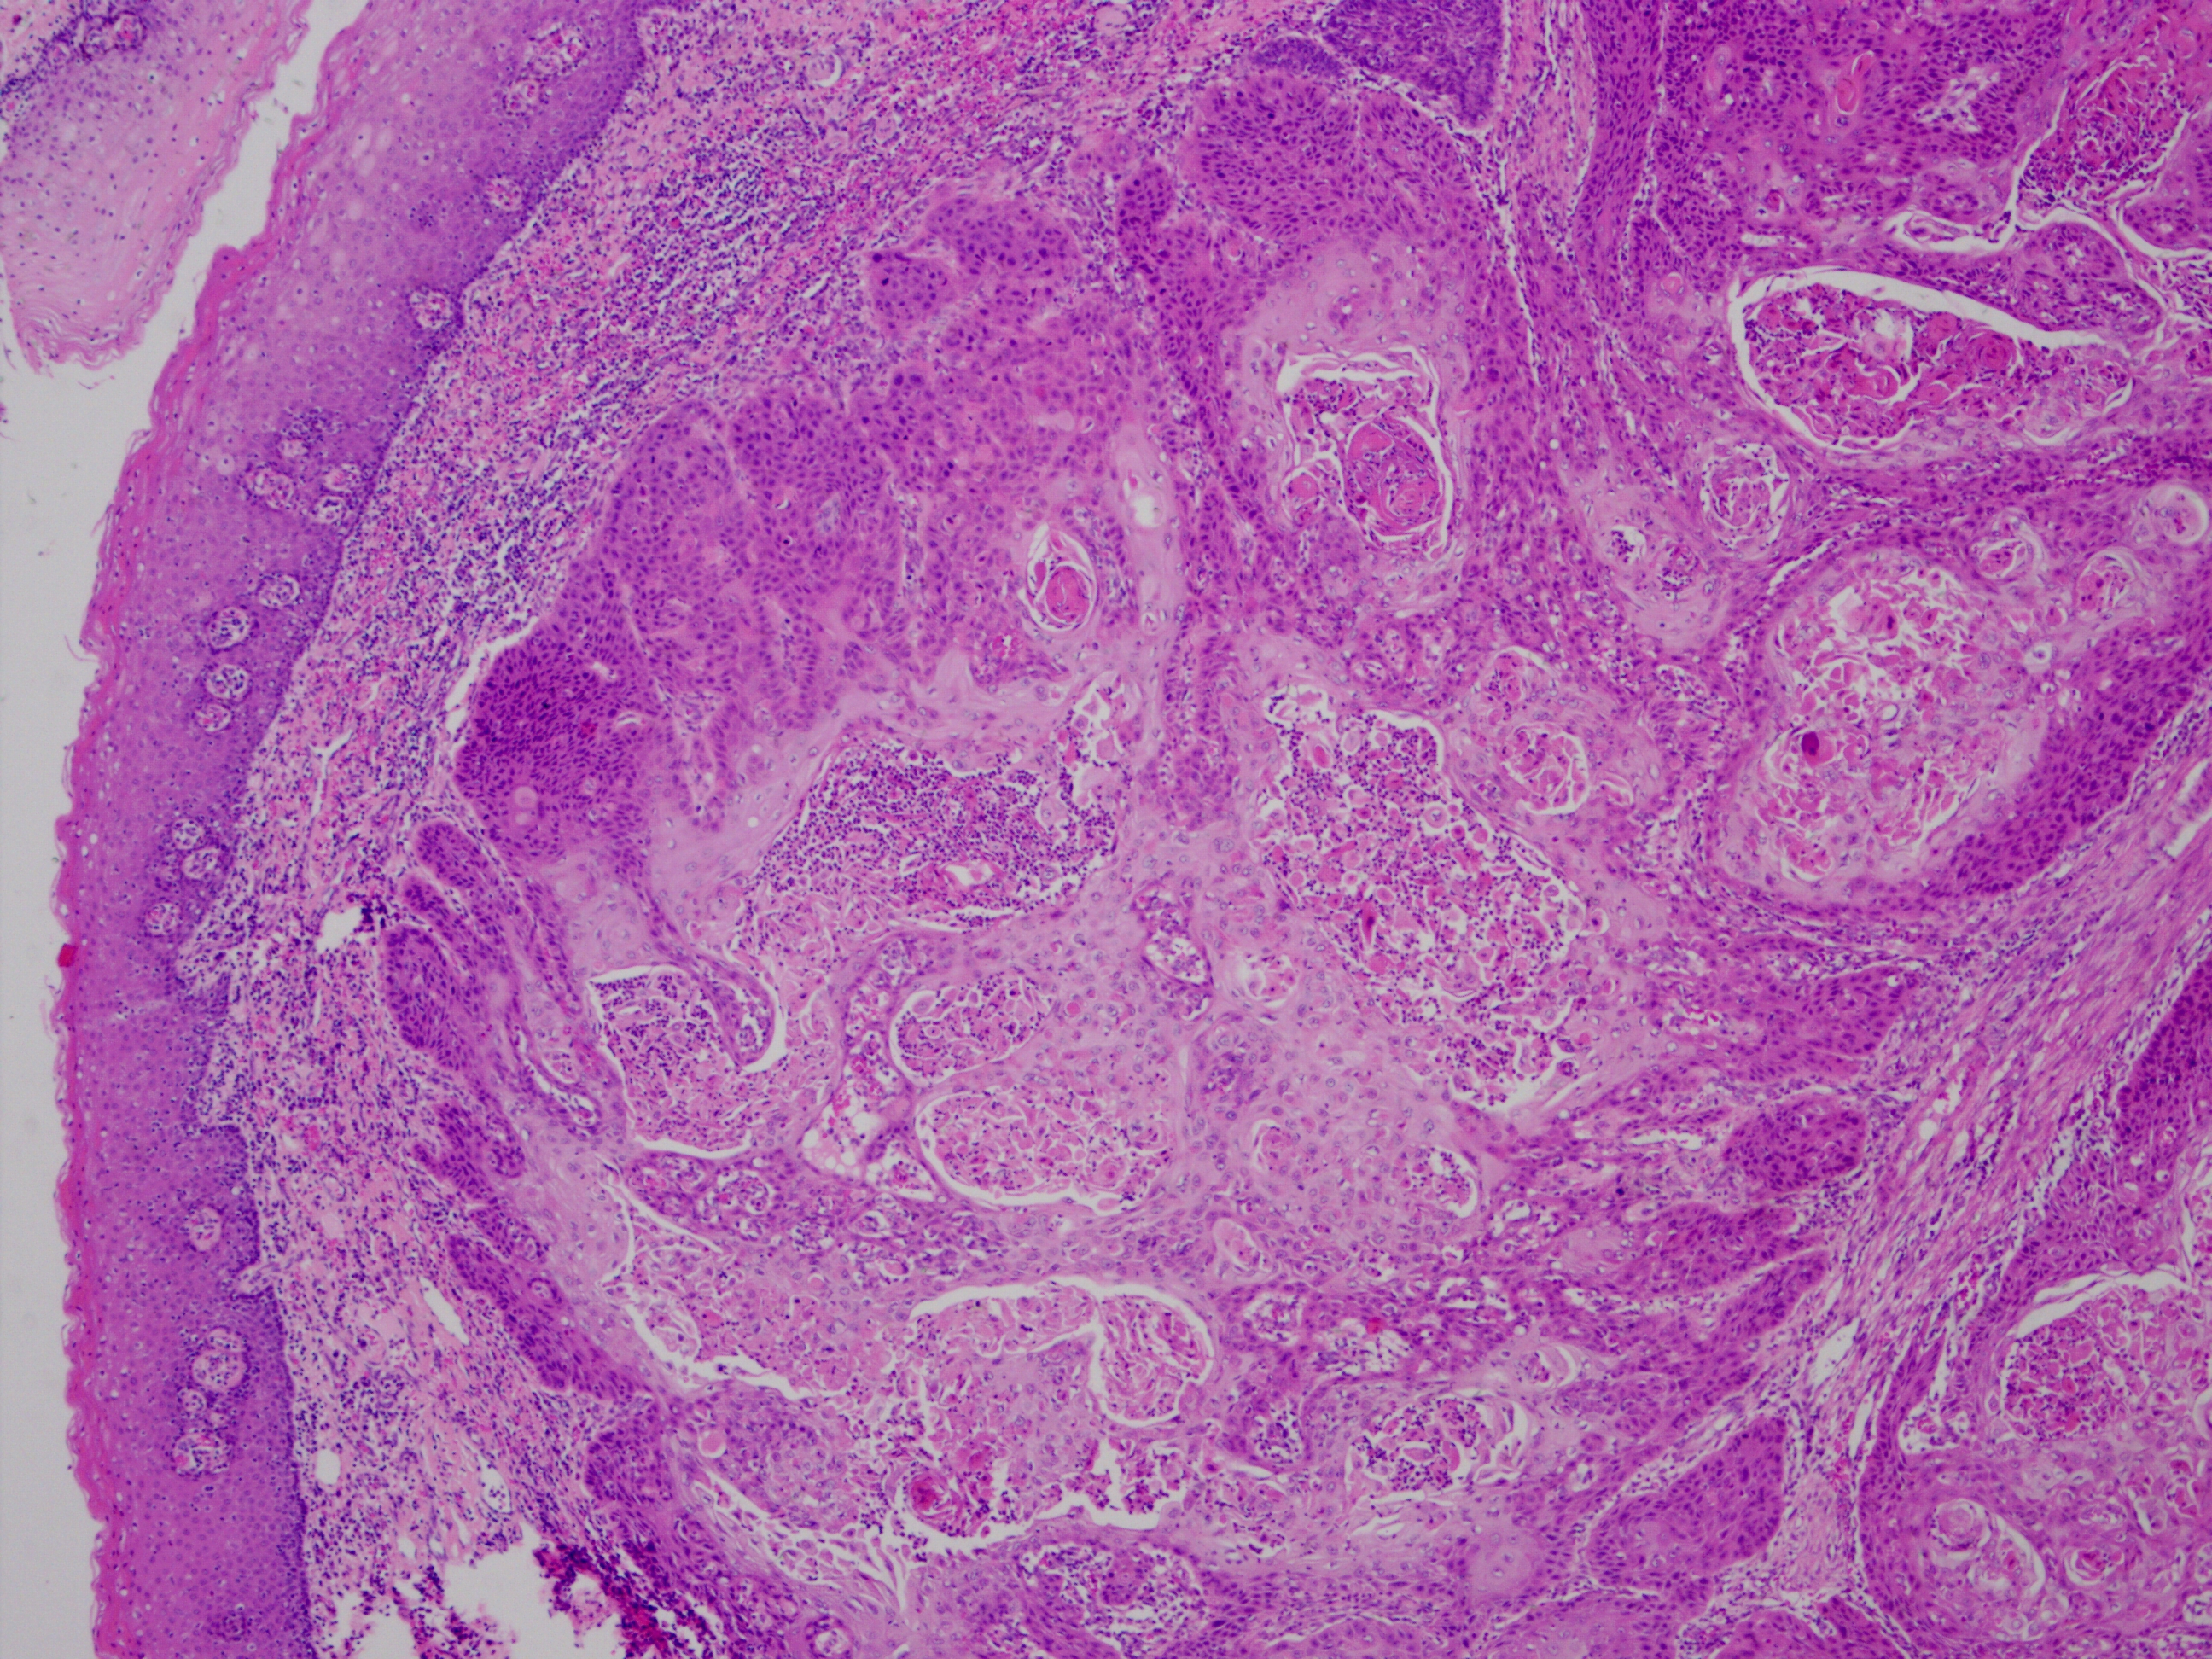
Above: 4x objective.
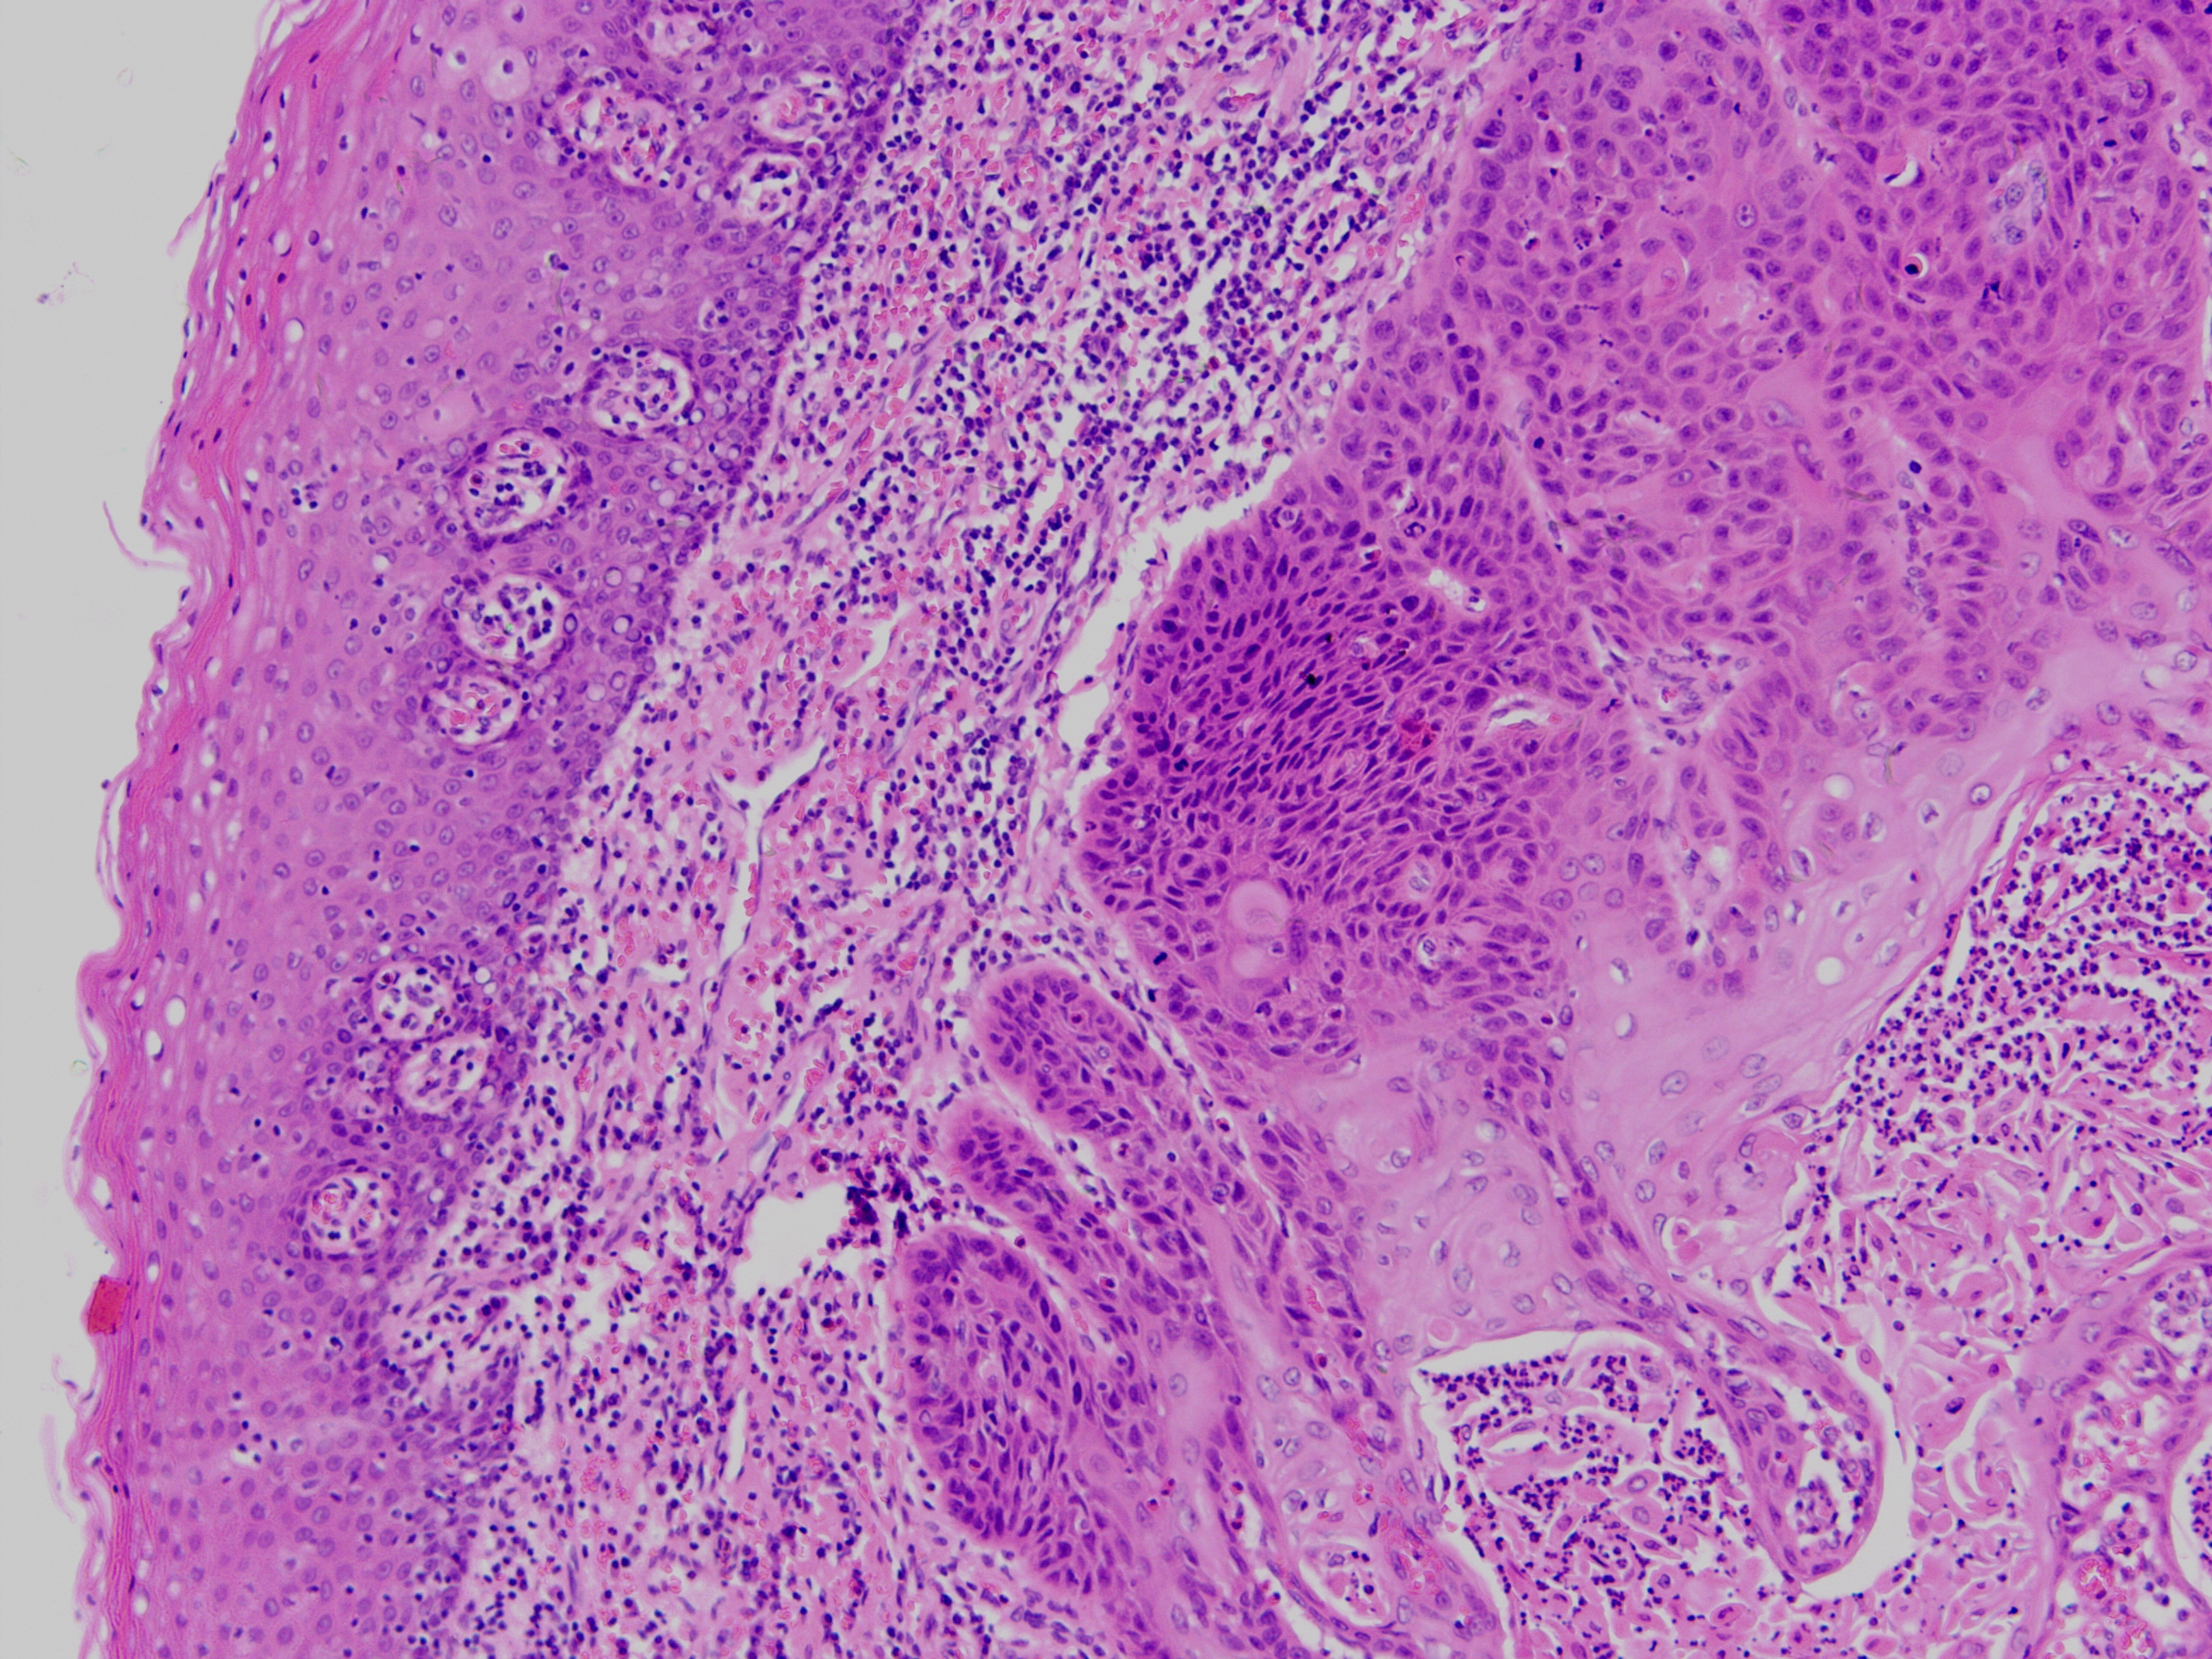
Above: 10x objective.
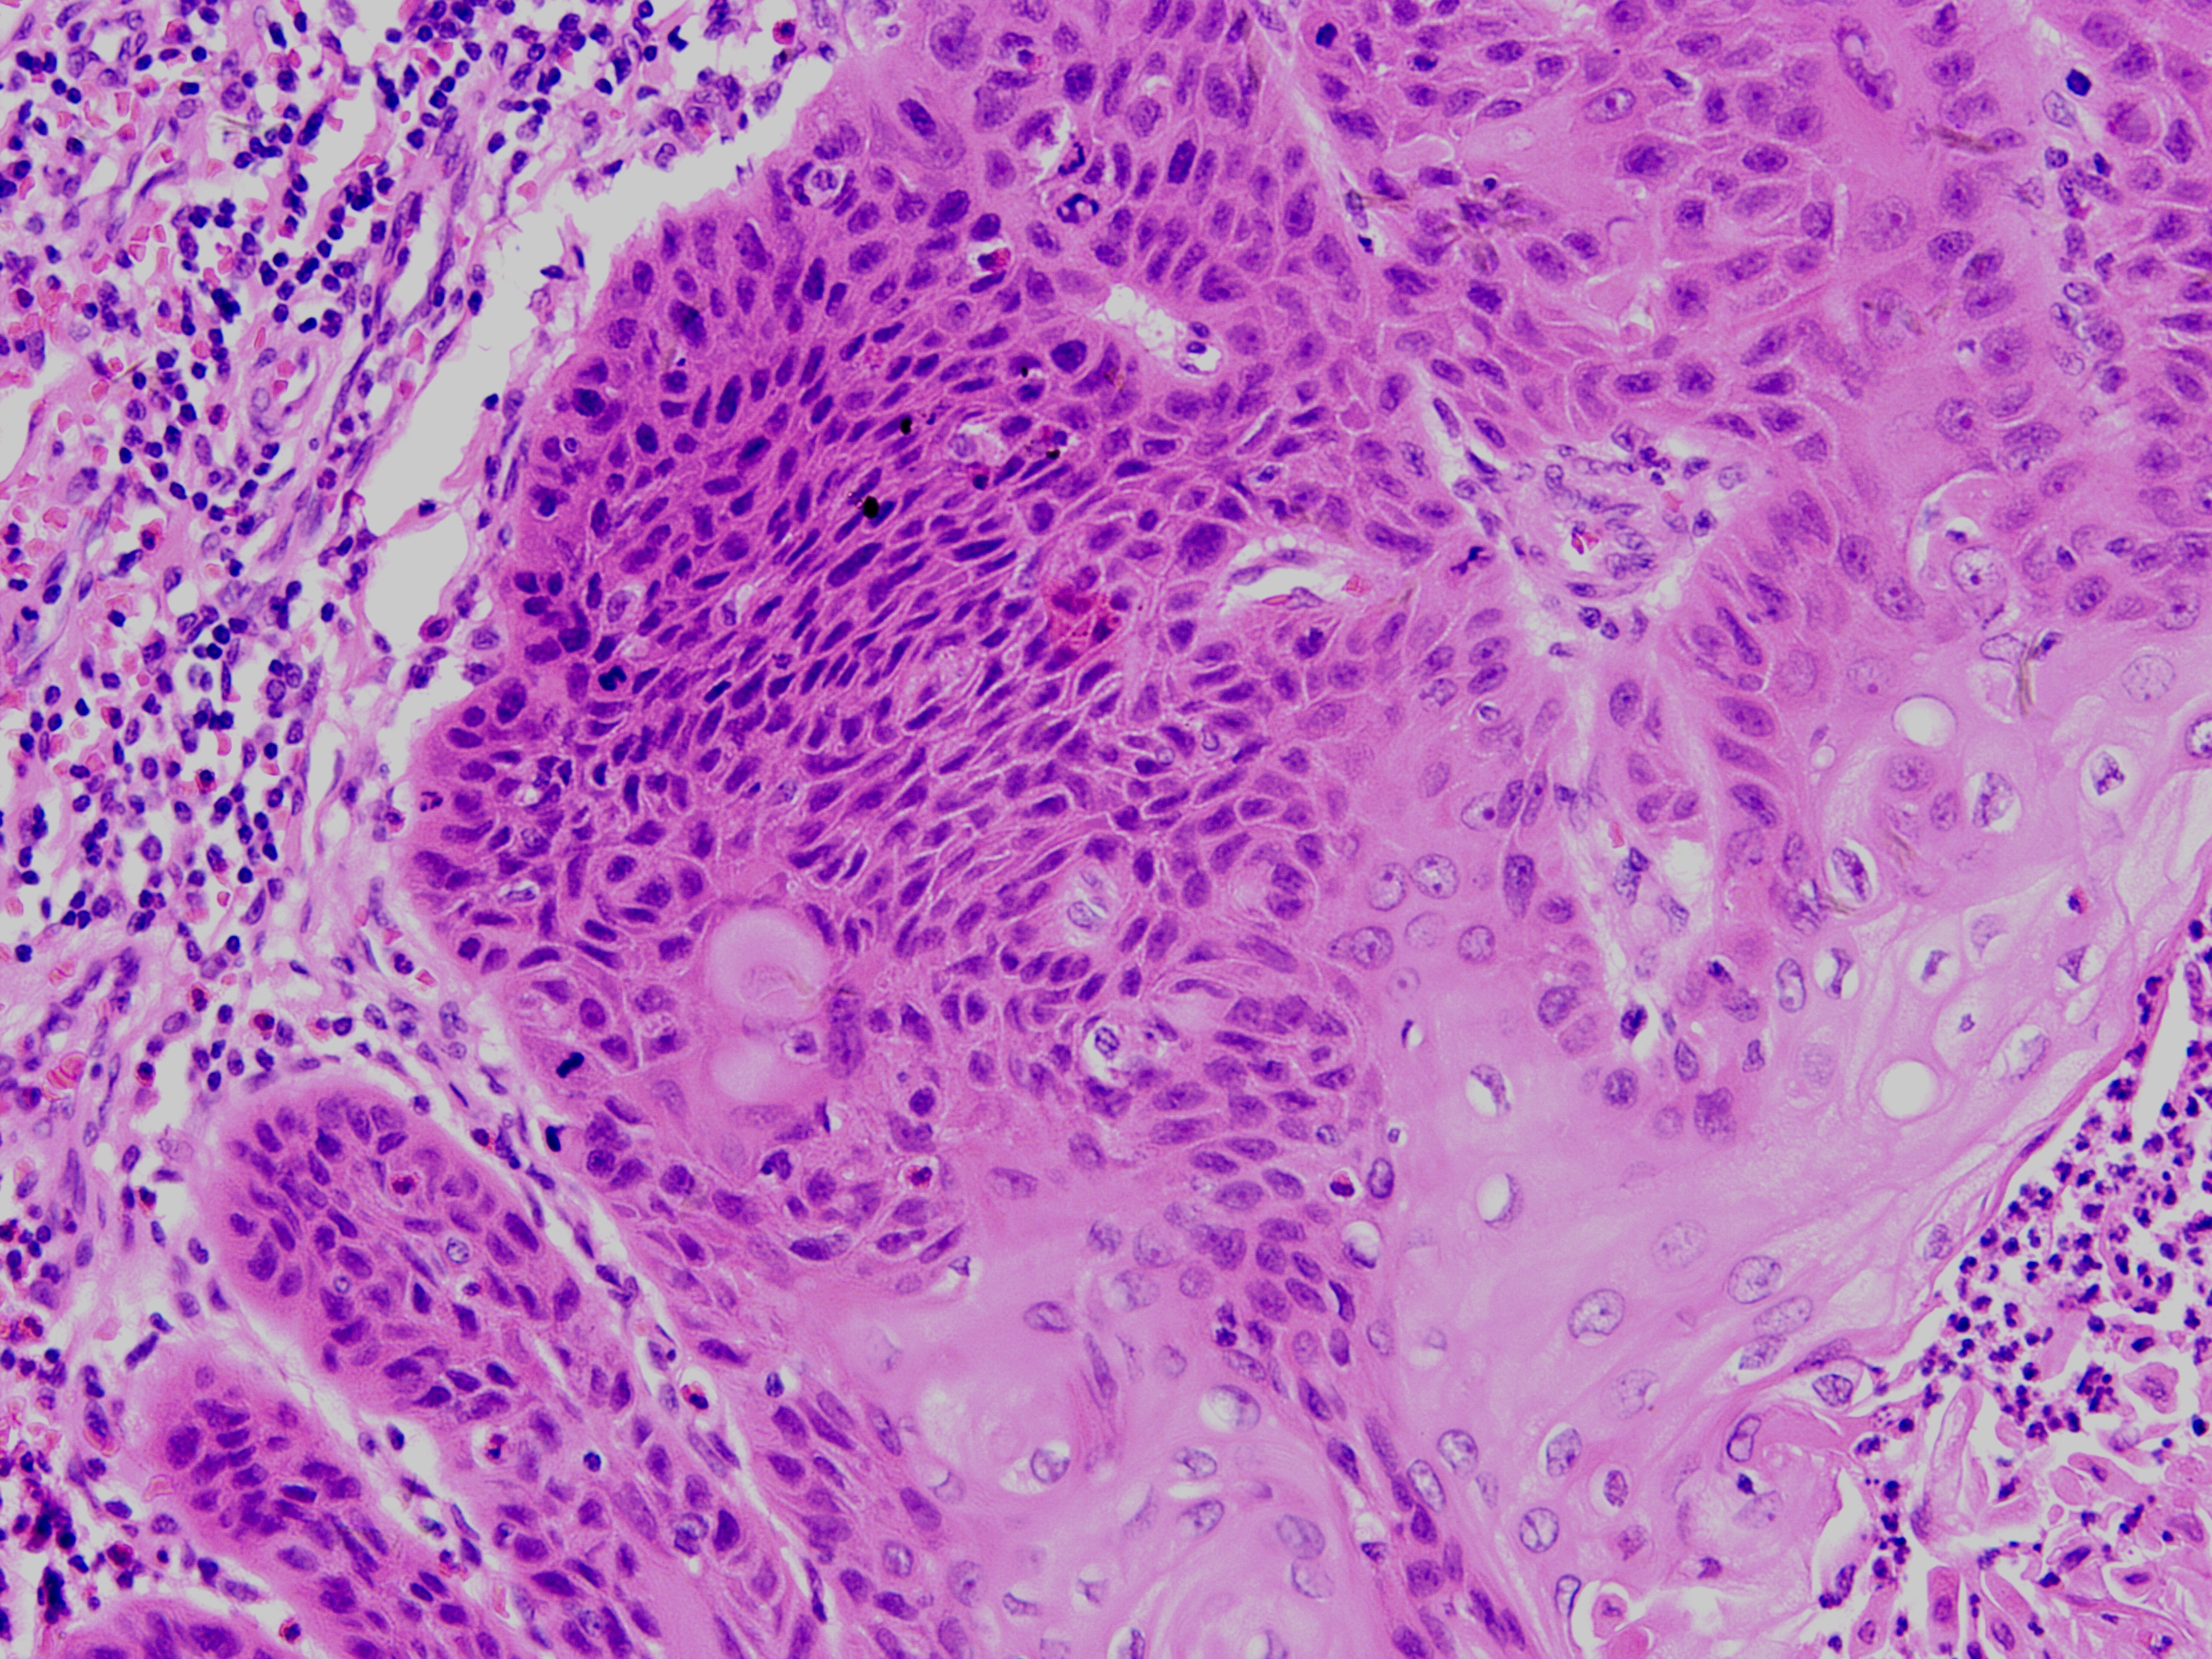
Above: 20x objective.
Light microscopy, hematoxylin and eosin stain, tissue from the gingiva or jaw. In view is the lesion.
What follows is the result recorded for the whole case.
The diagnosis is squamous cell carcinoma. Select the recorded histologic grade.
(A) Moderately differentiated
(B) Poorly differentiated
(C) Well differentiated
Well differentiated (option C).